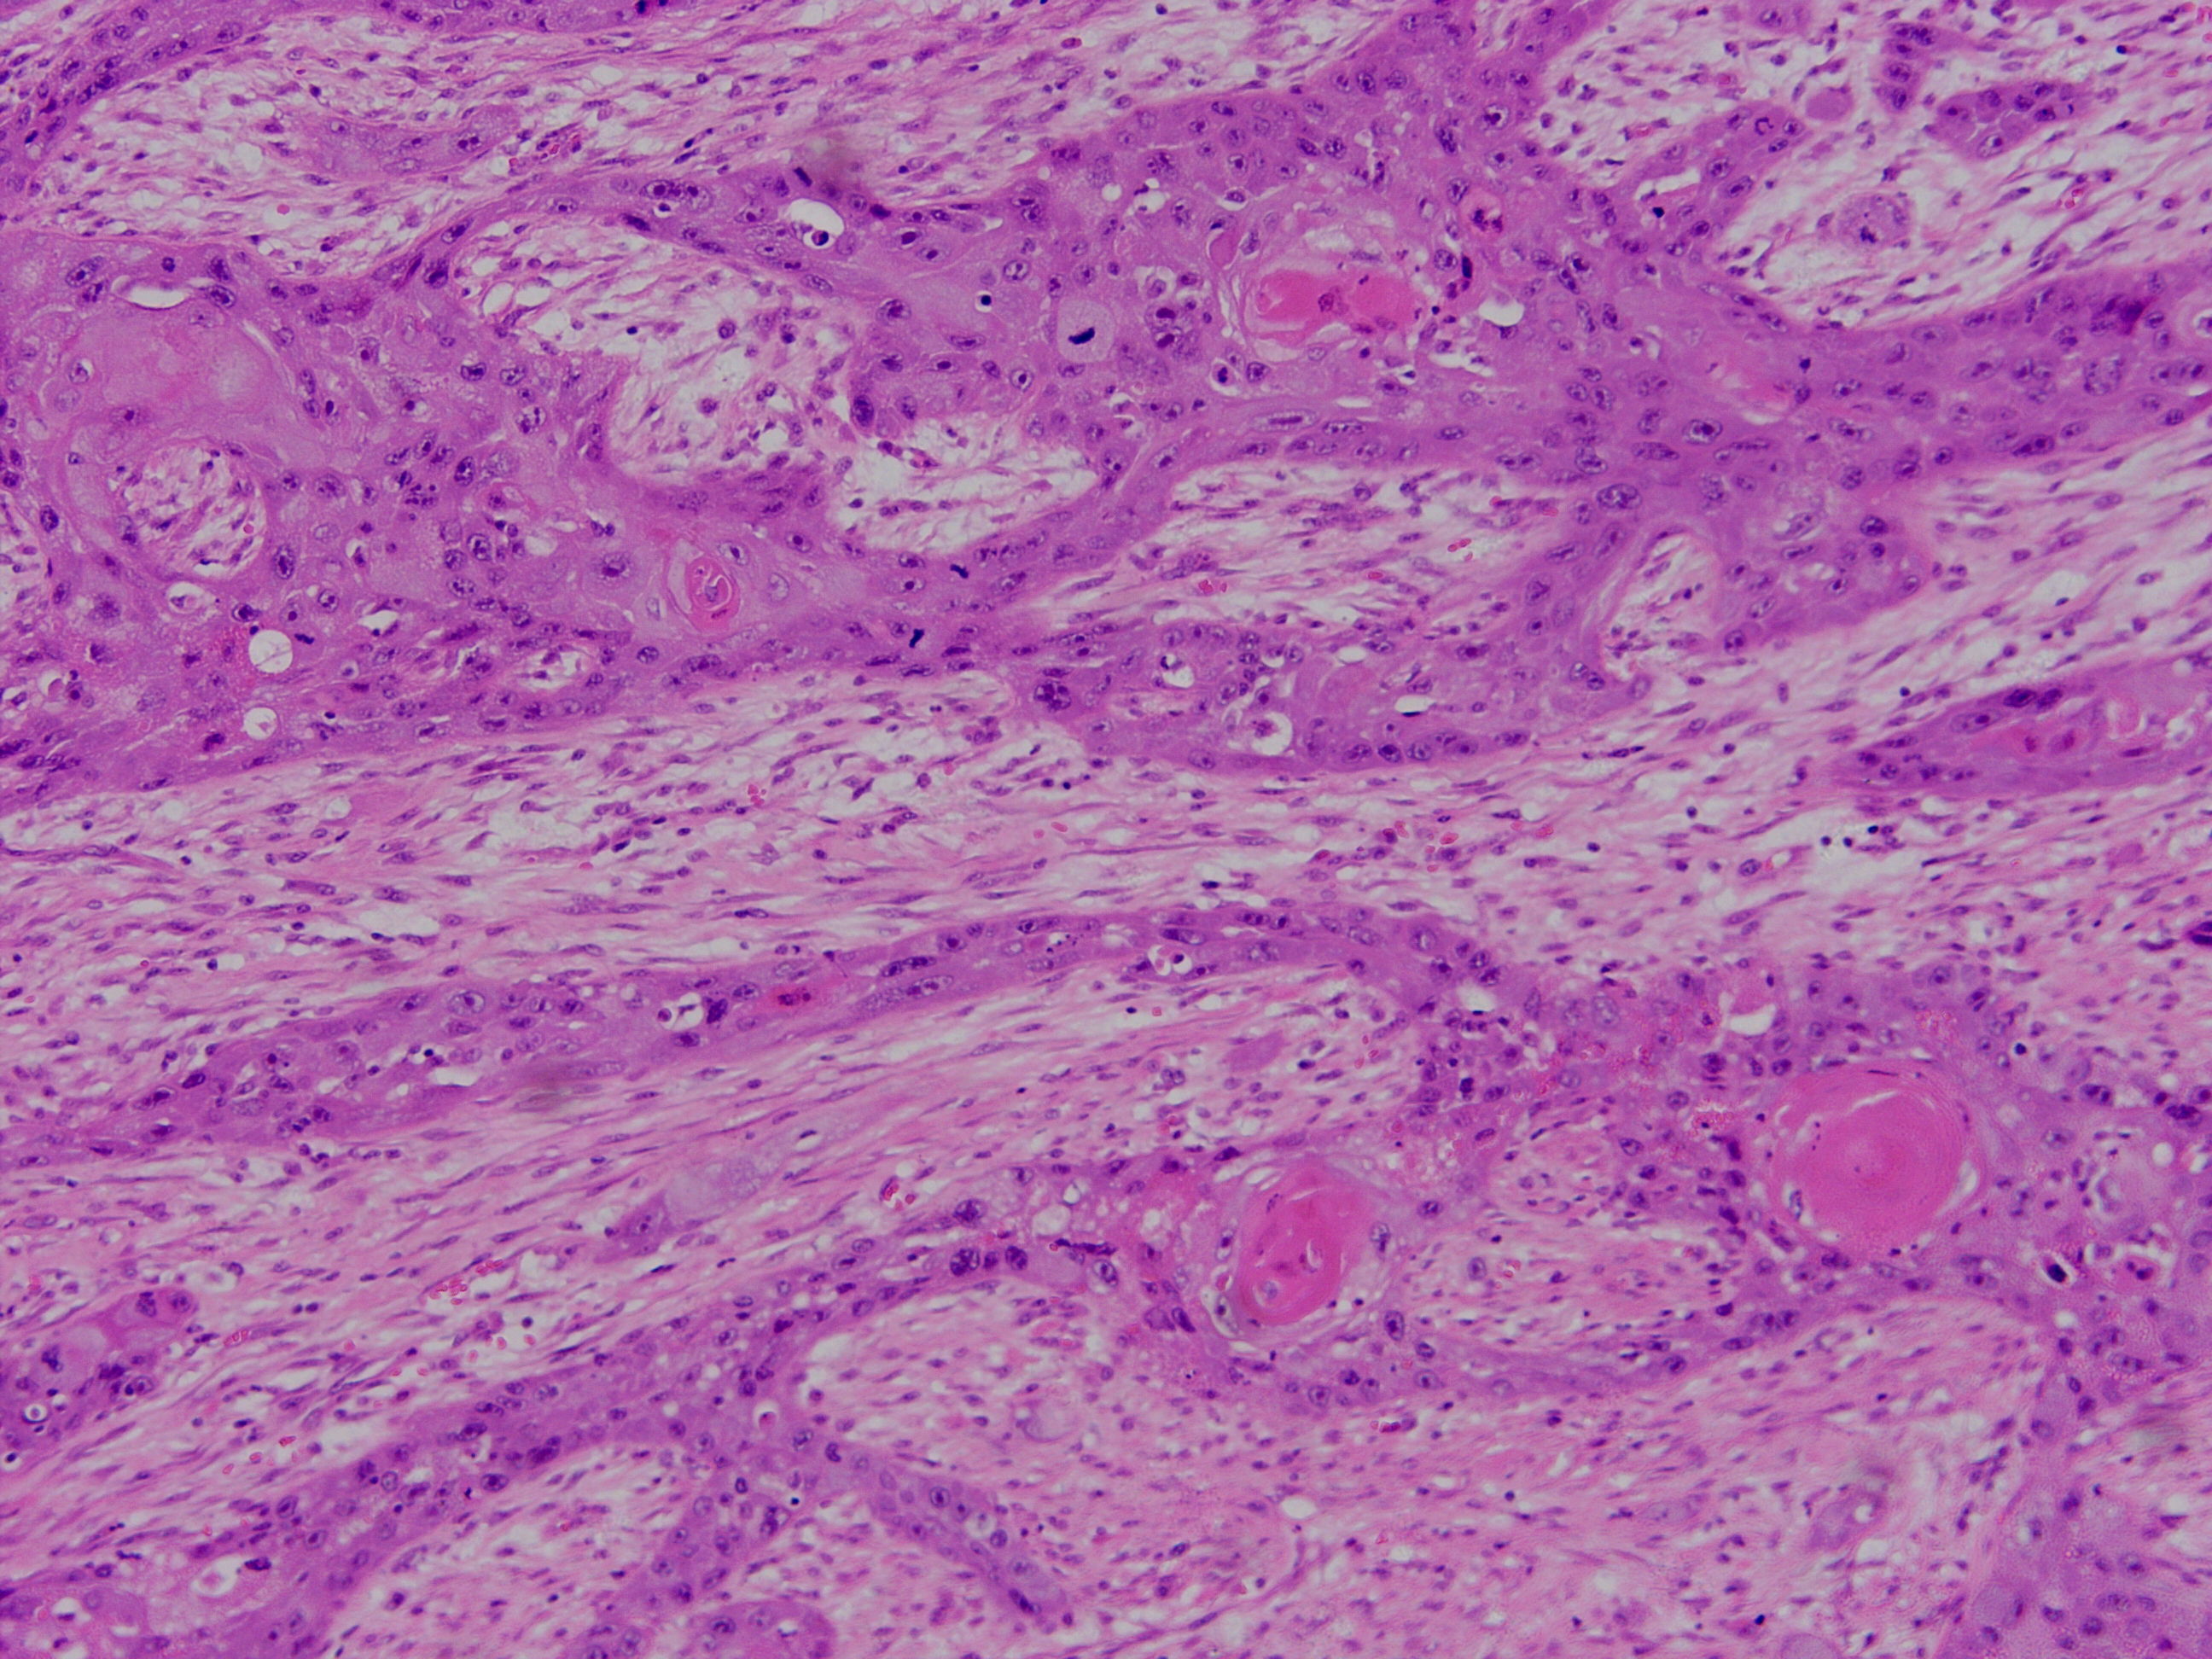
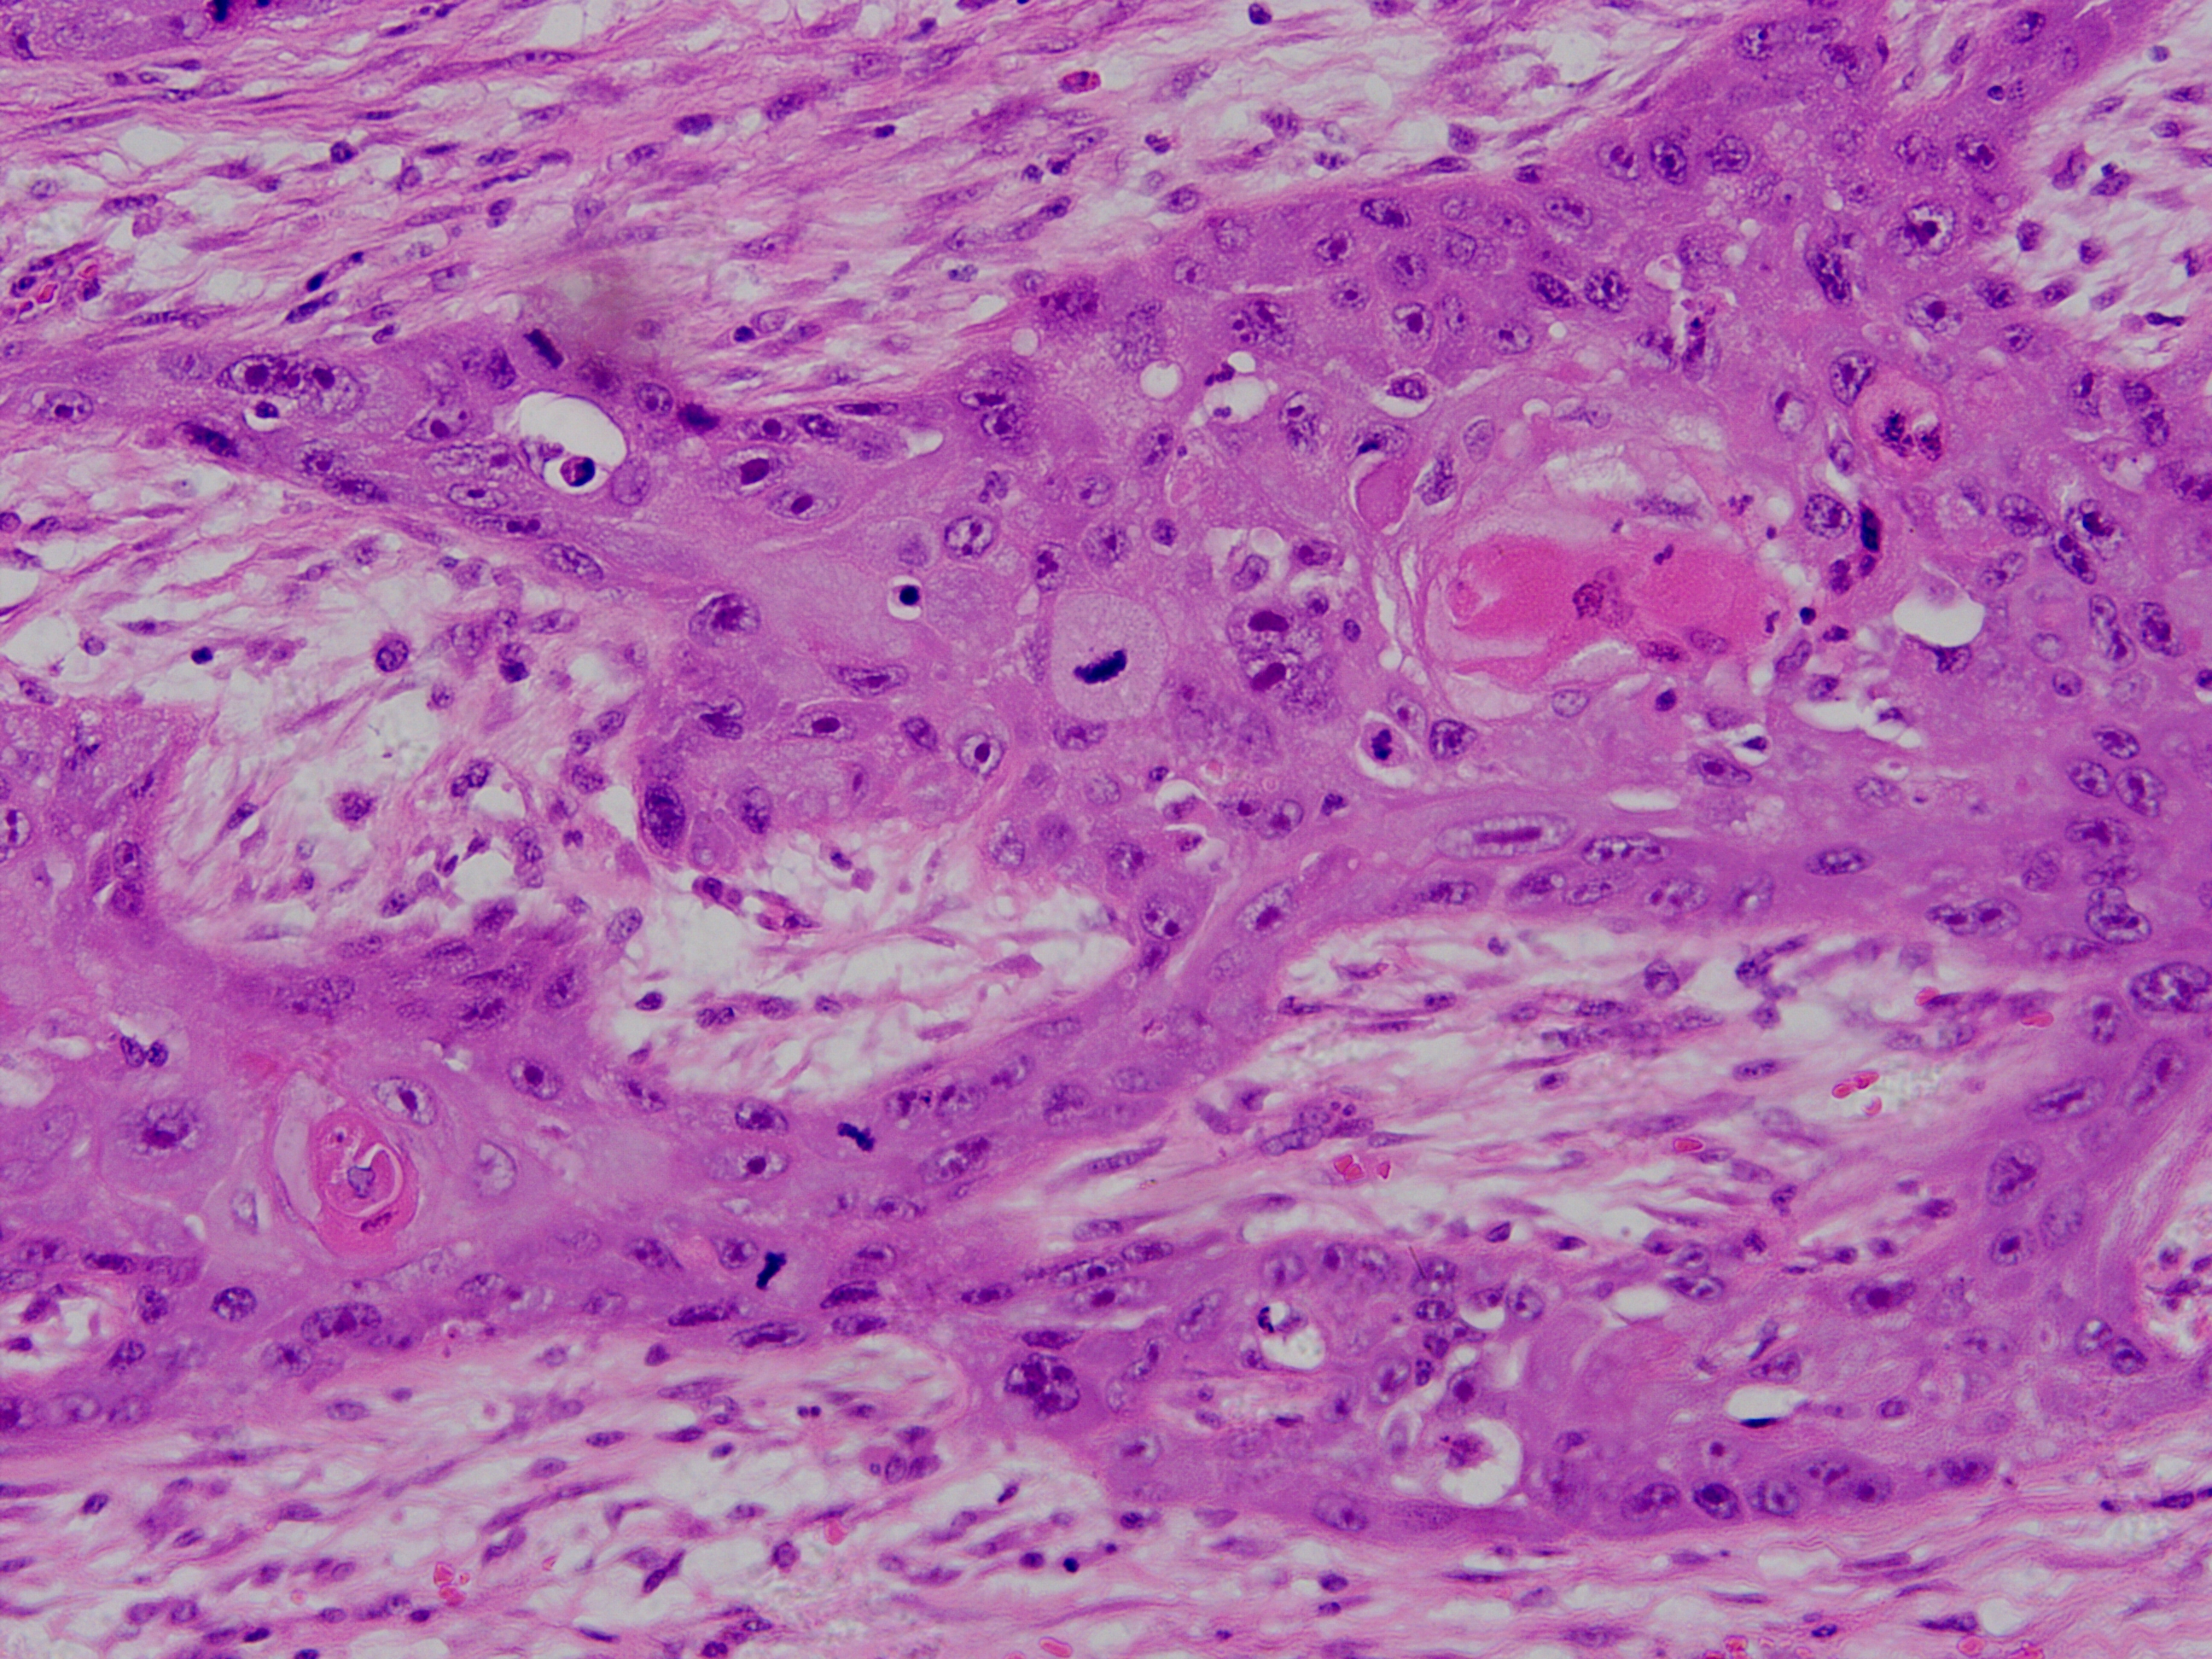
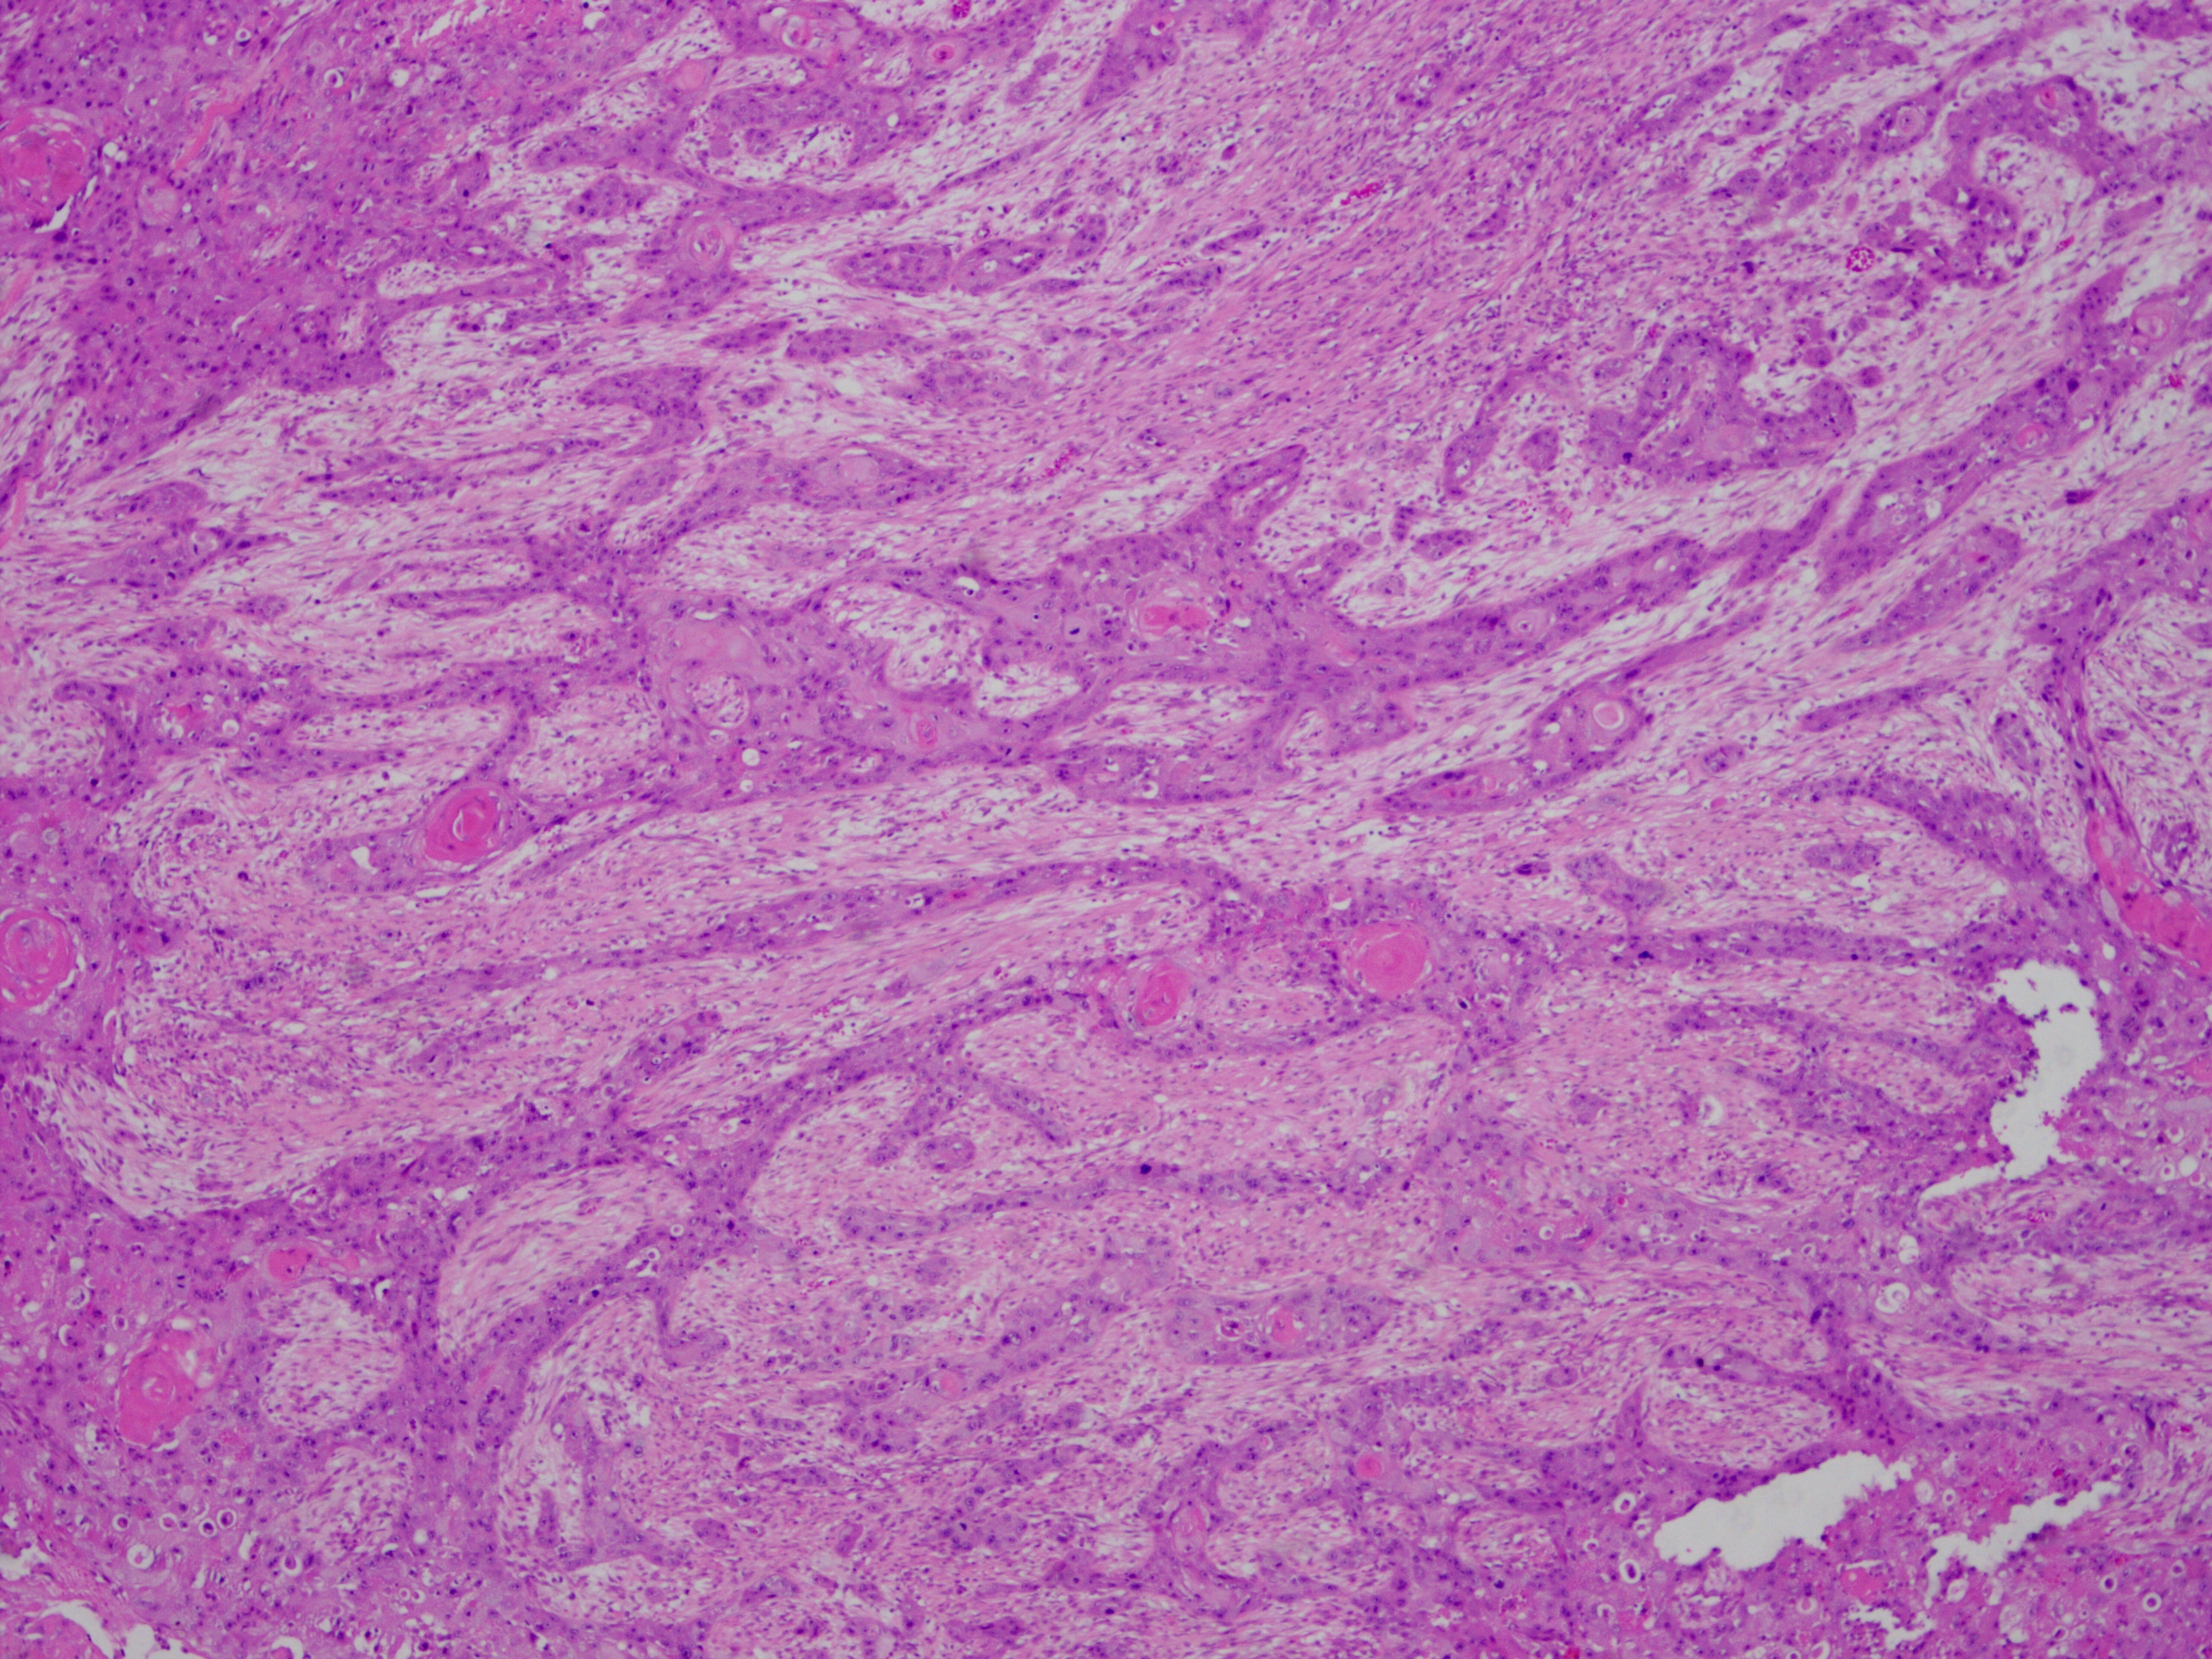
Light microscopy, hematoxylin and eosin stain, tissue from the gingiva or jaw. In view is the central part of the tumor using 10x, 20x and 4x objectives, in that order.
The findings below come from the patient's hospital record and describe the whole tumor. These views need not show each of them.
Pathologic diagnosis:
Squamous cell carcinoma, poorly differentiated.
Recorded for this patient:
The record notes metastasis to head and neck lymph nodes. No evidence of perineural invasion or vascular invasion is recorded. The resection margin was clear of tumor.